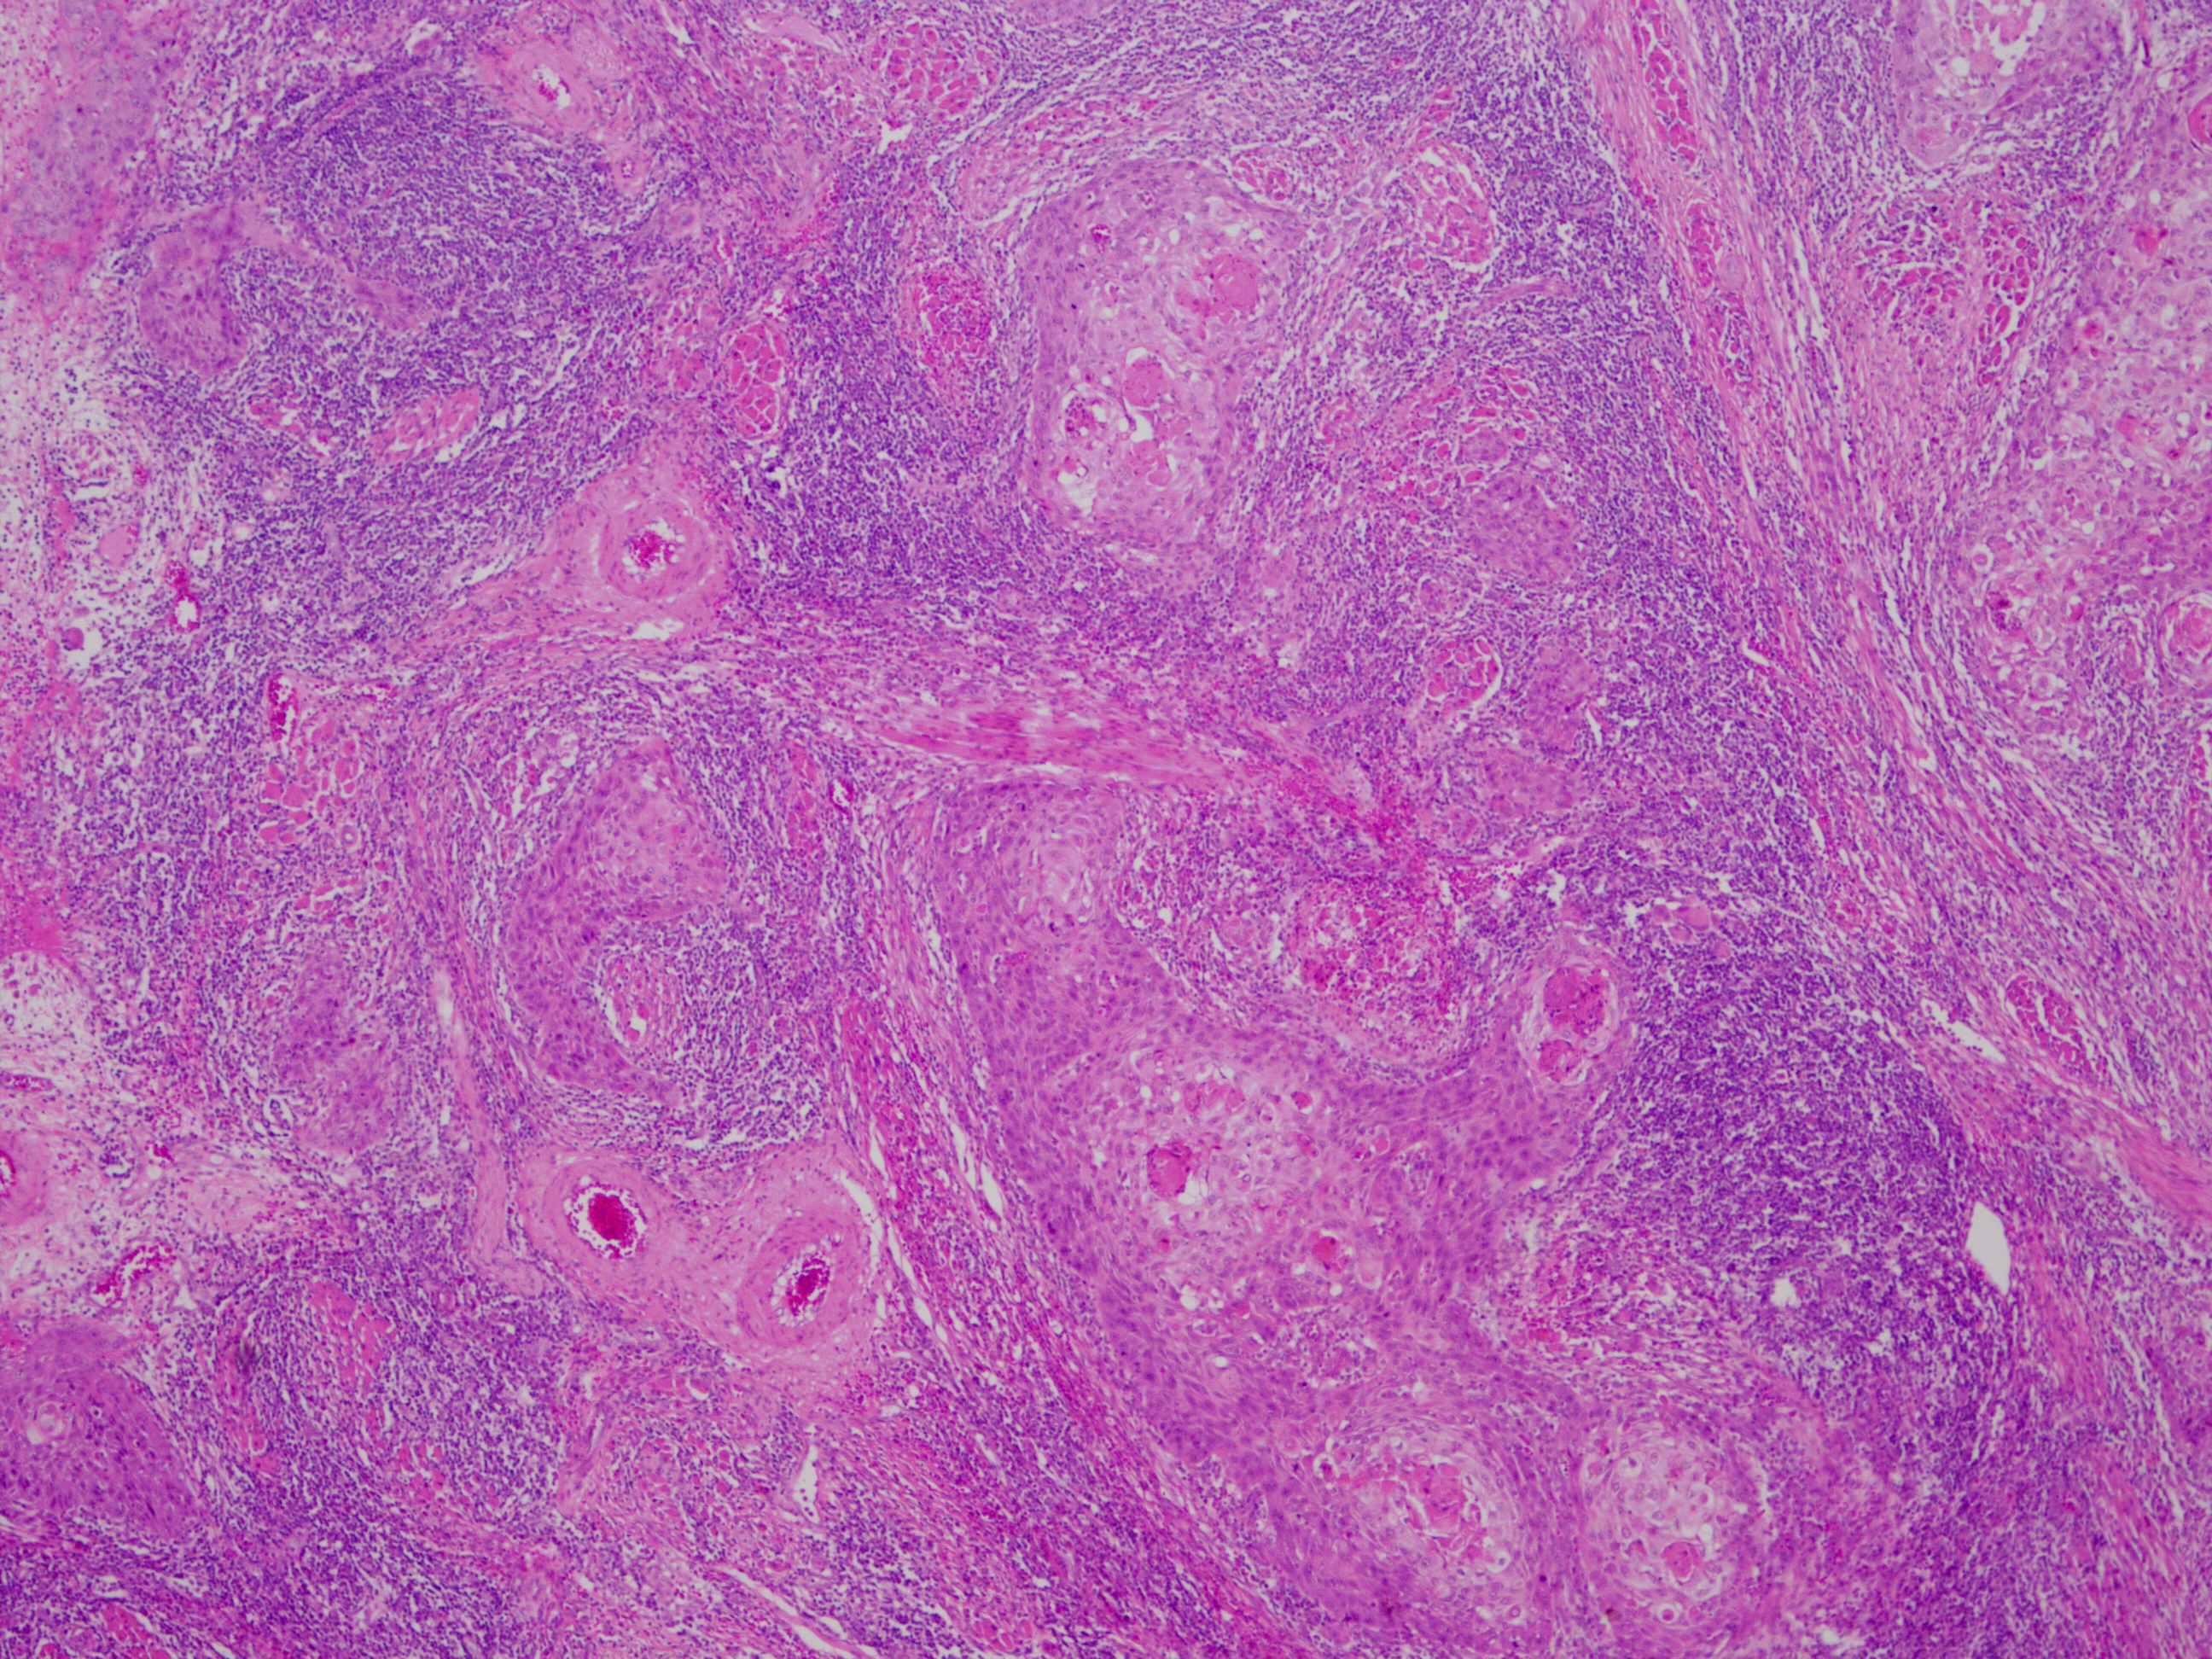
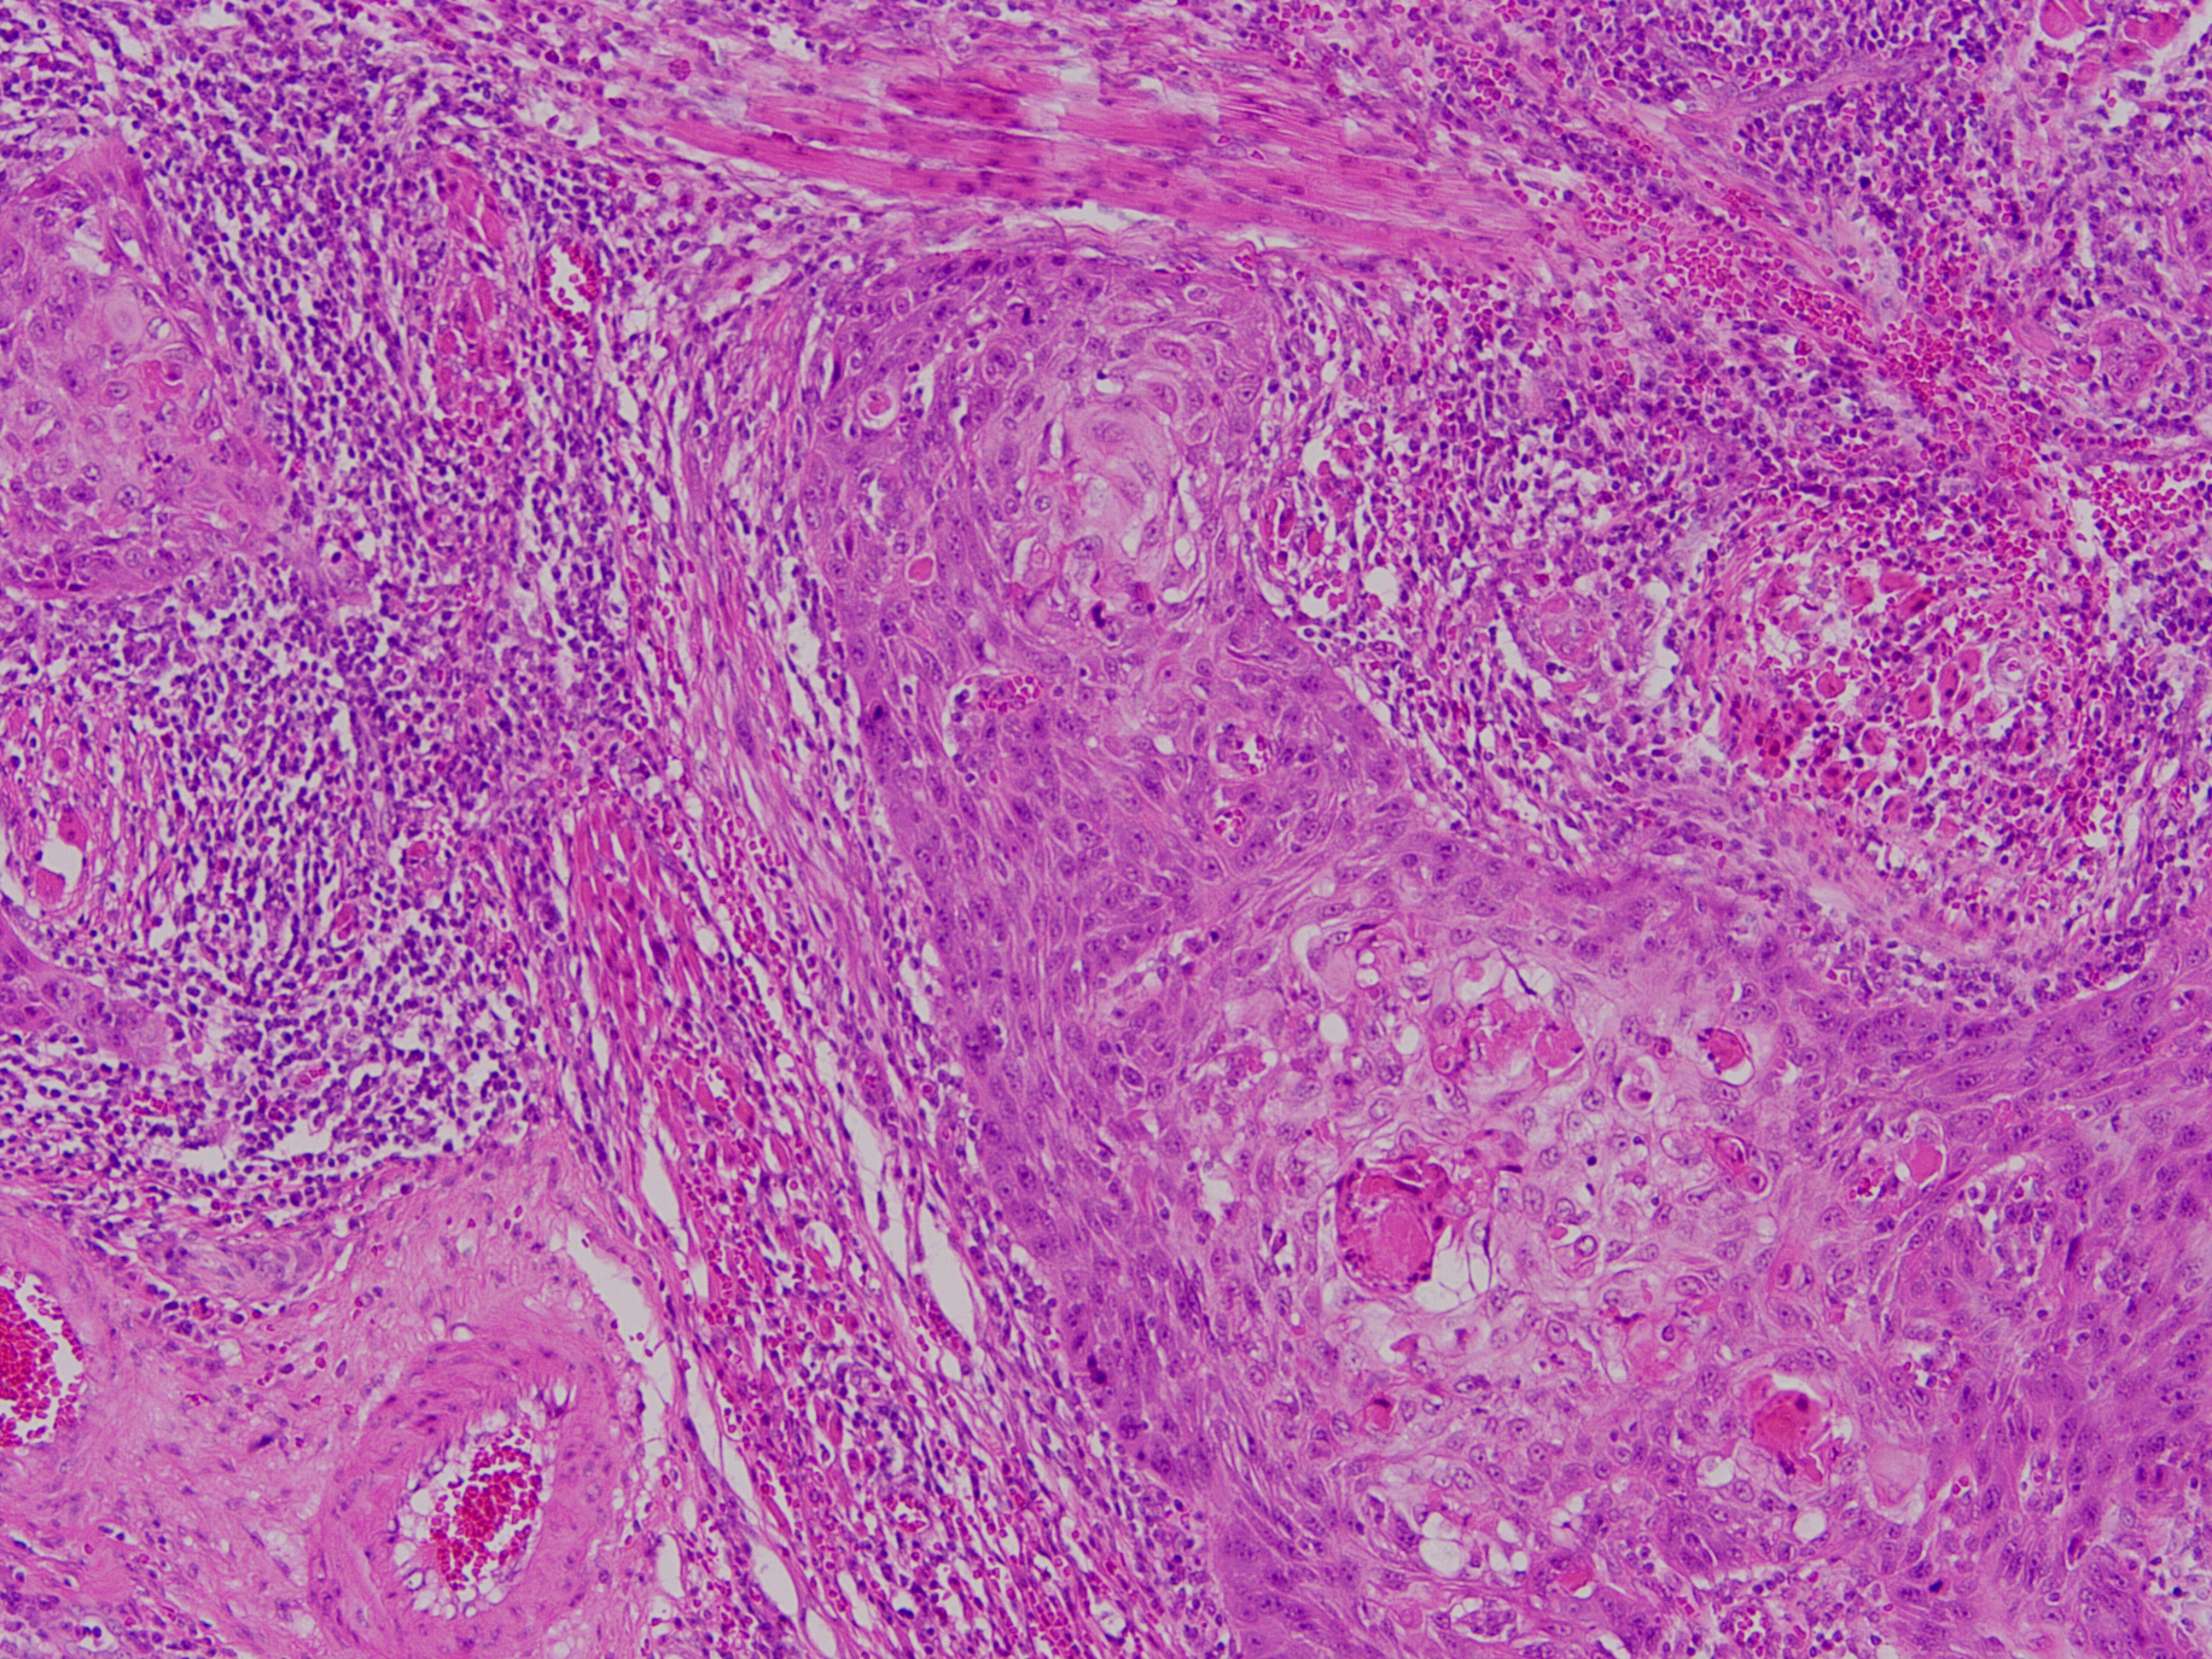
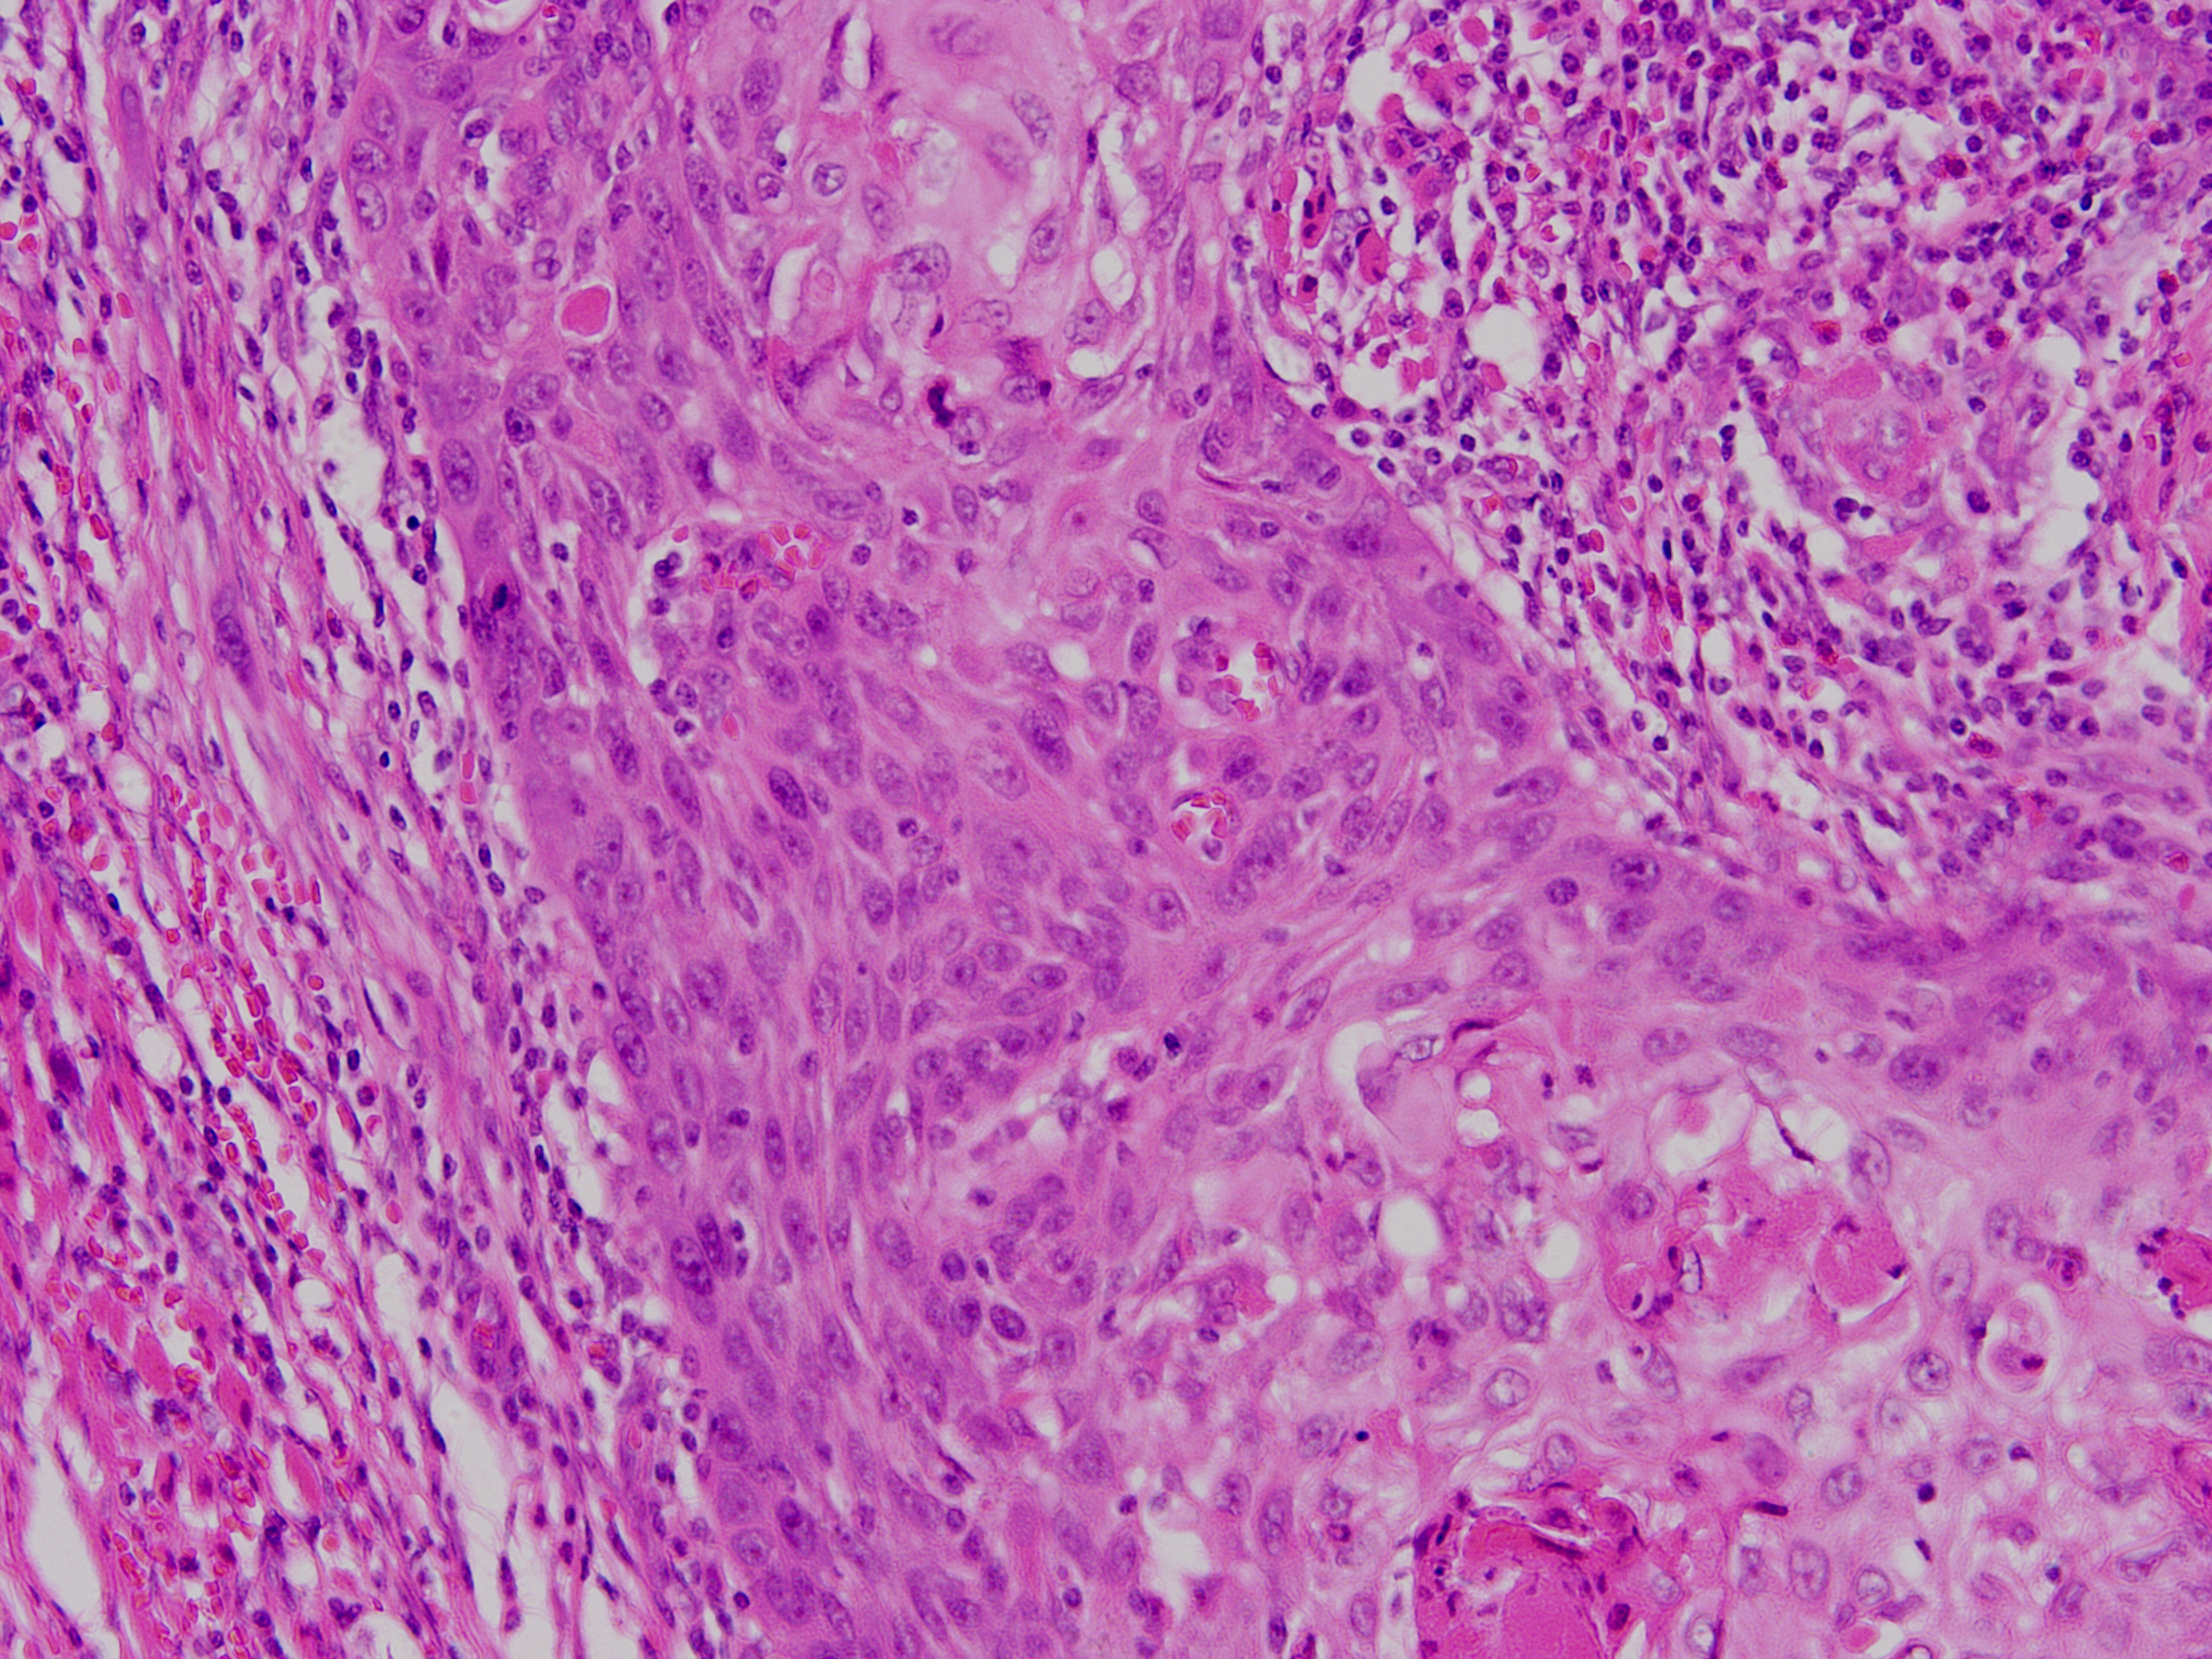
Hematoxylin and eosin section from the tongue, with the core of the tumor photographed through the microscope at total magnifications of 40×, 100× and 200×, in that order.
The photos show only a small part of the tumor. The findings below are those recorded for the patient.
{"diagnosis": "oral squamous cell carcinoma", "differentiation": "moderately differentiated", "recorded_in_chart": {"perineural_invasion": false, "vascular_invasion": false, "lymph_node_metastasis": false, "surgical_margin": "negative"}}